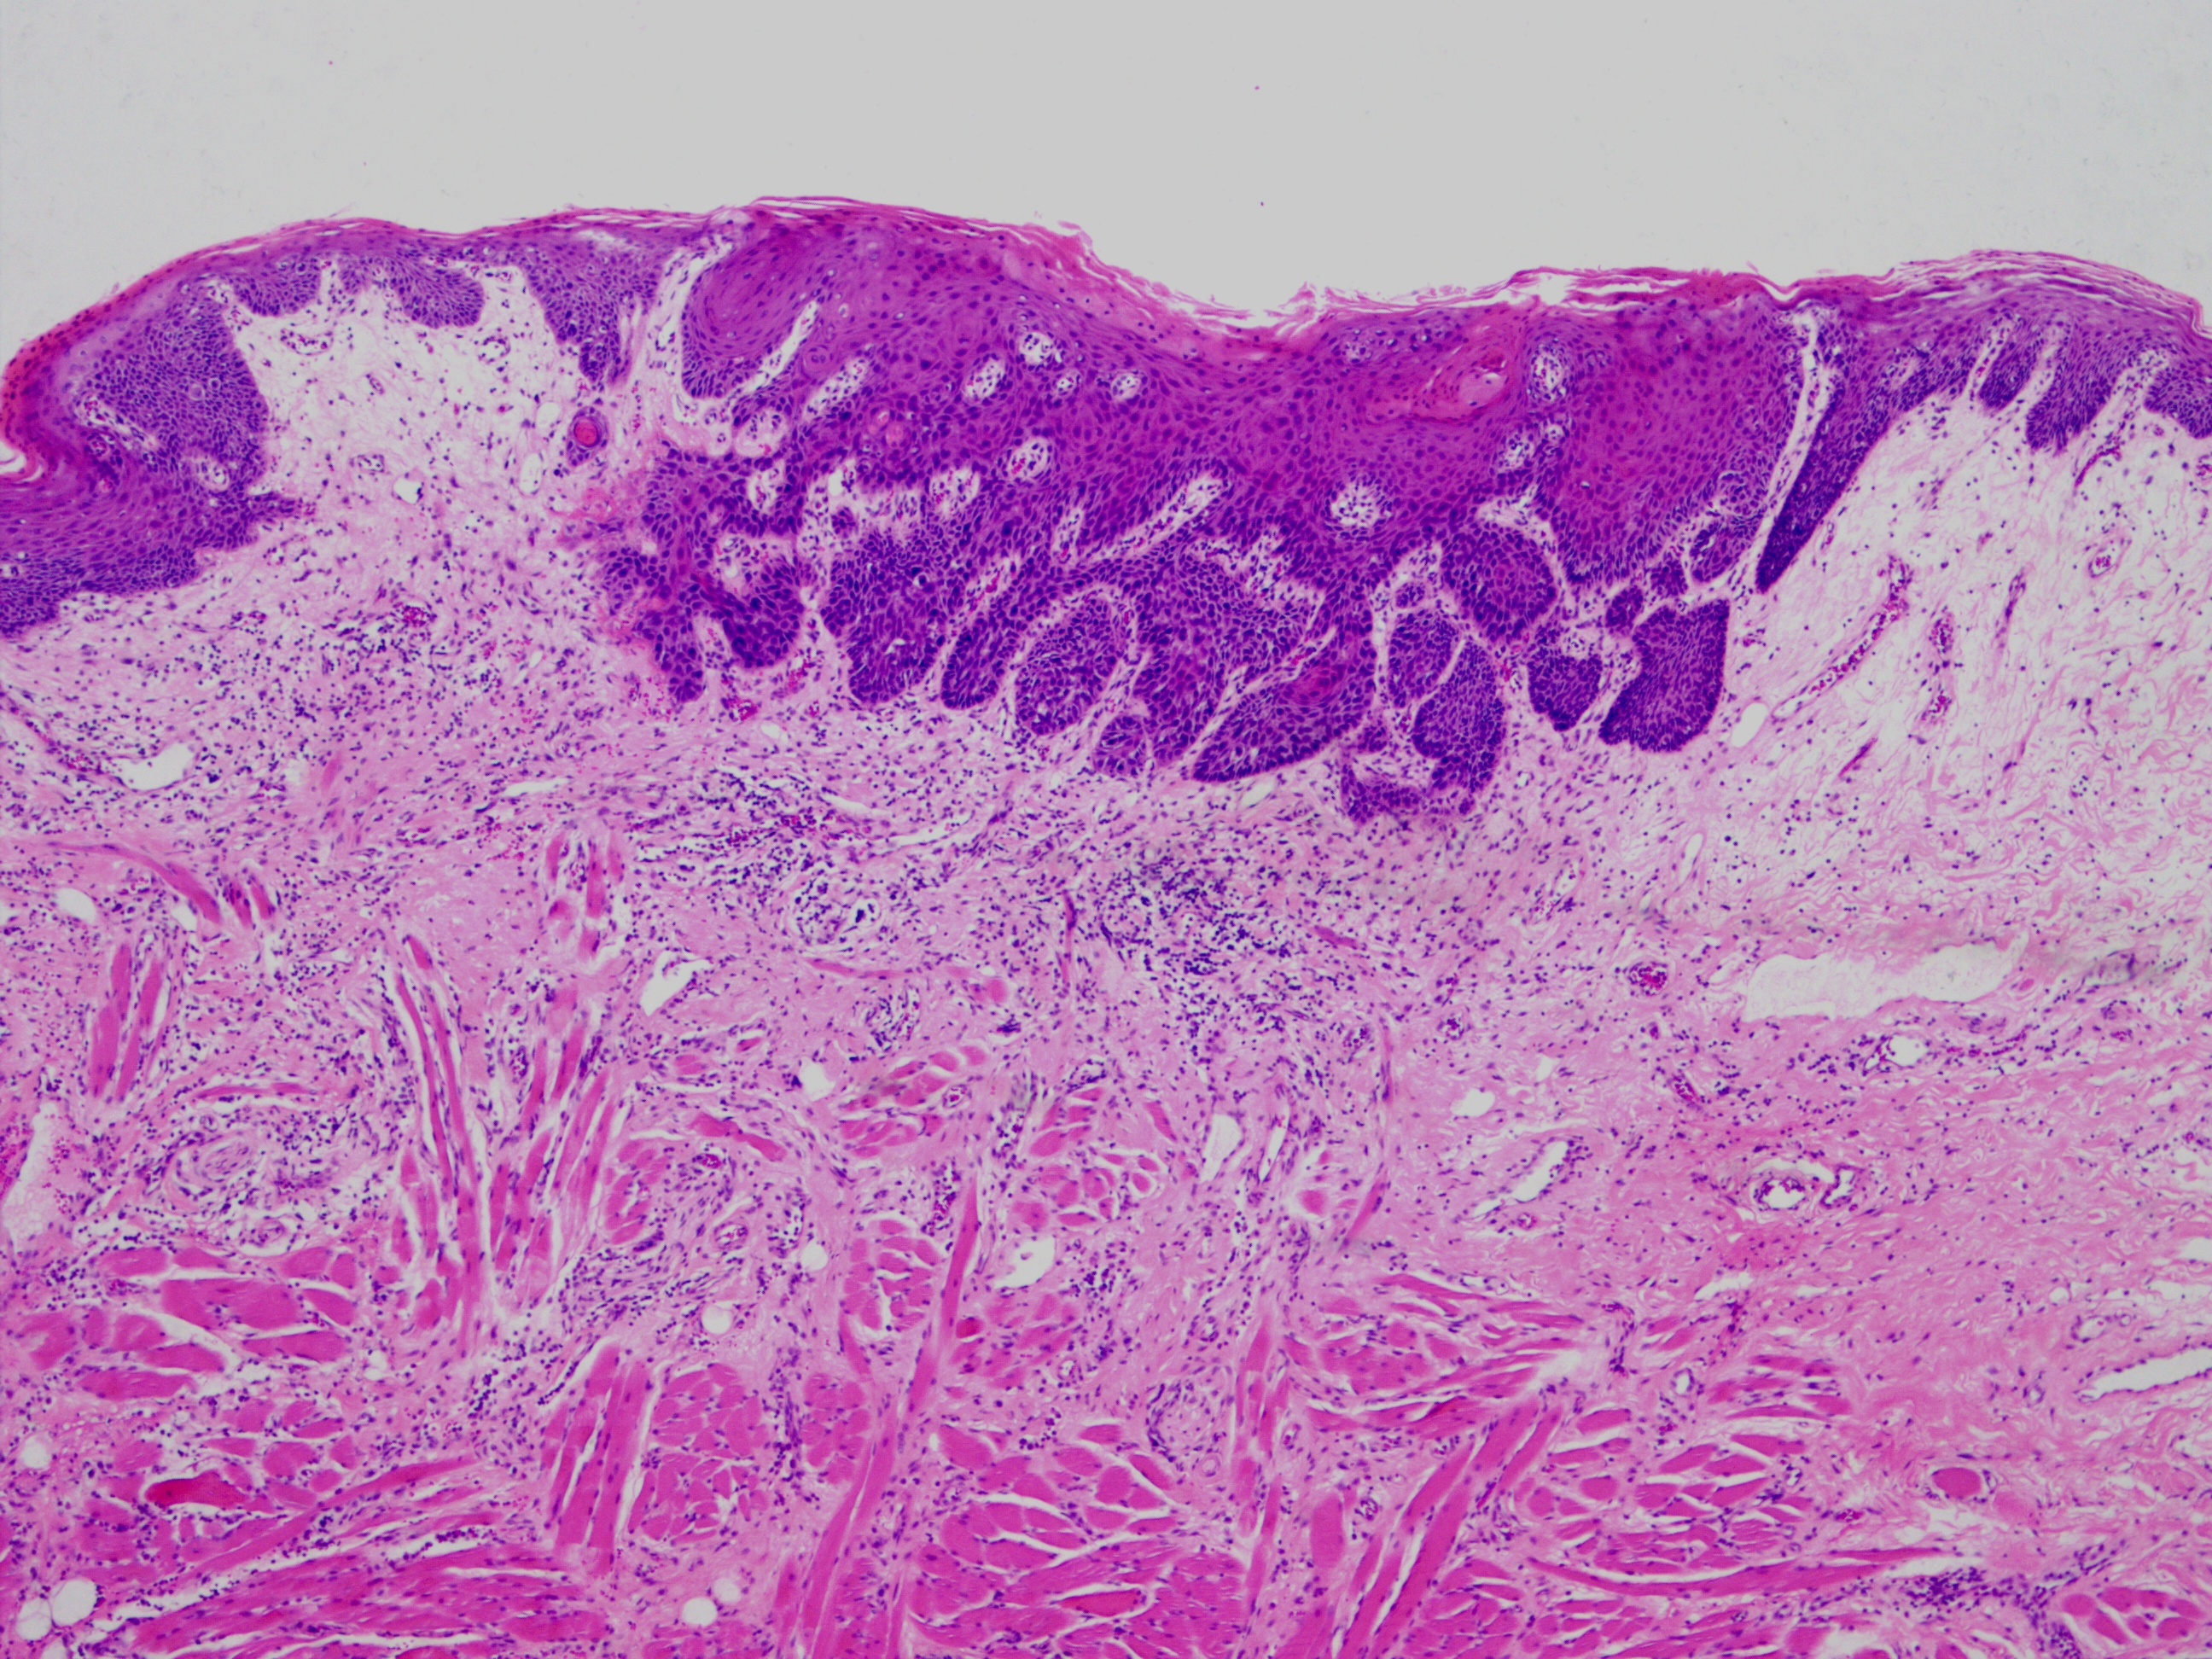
(H&E, original magnification x40)
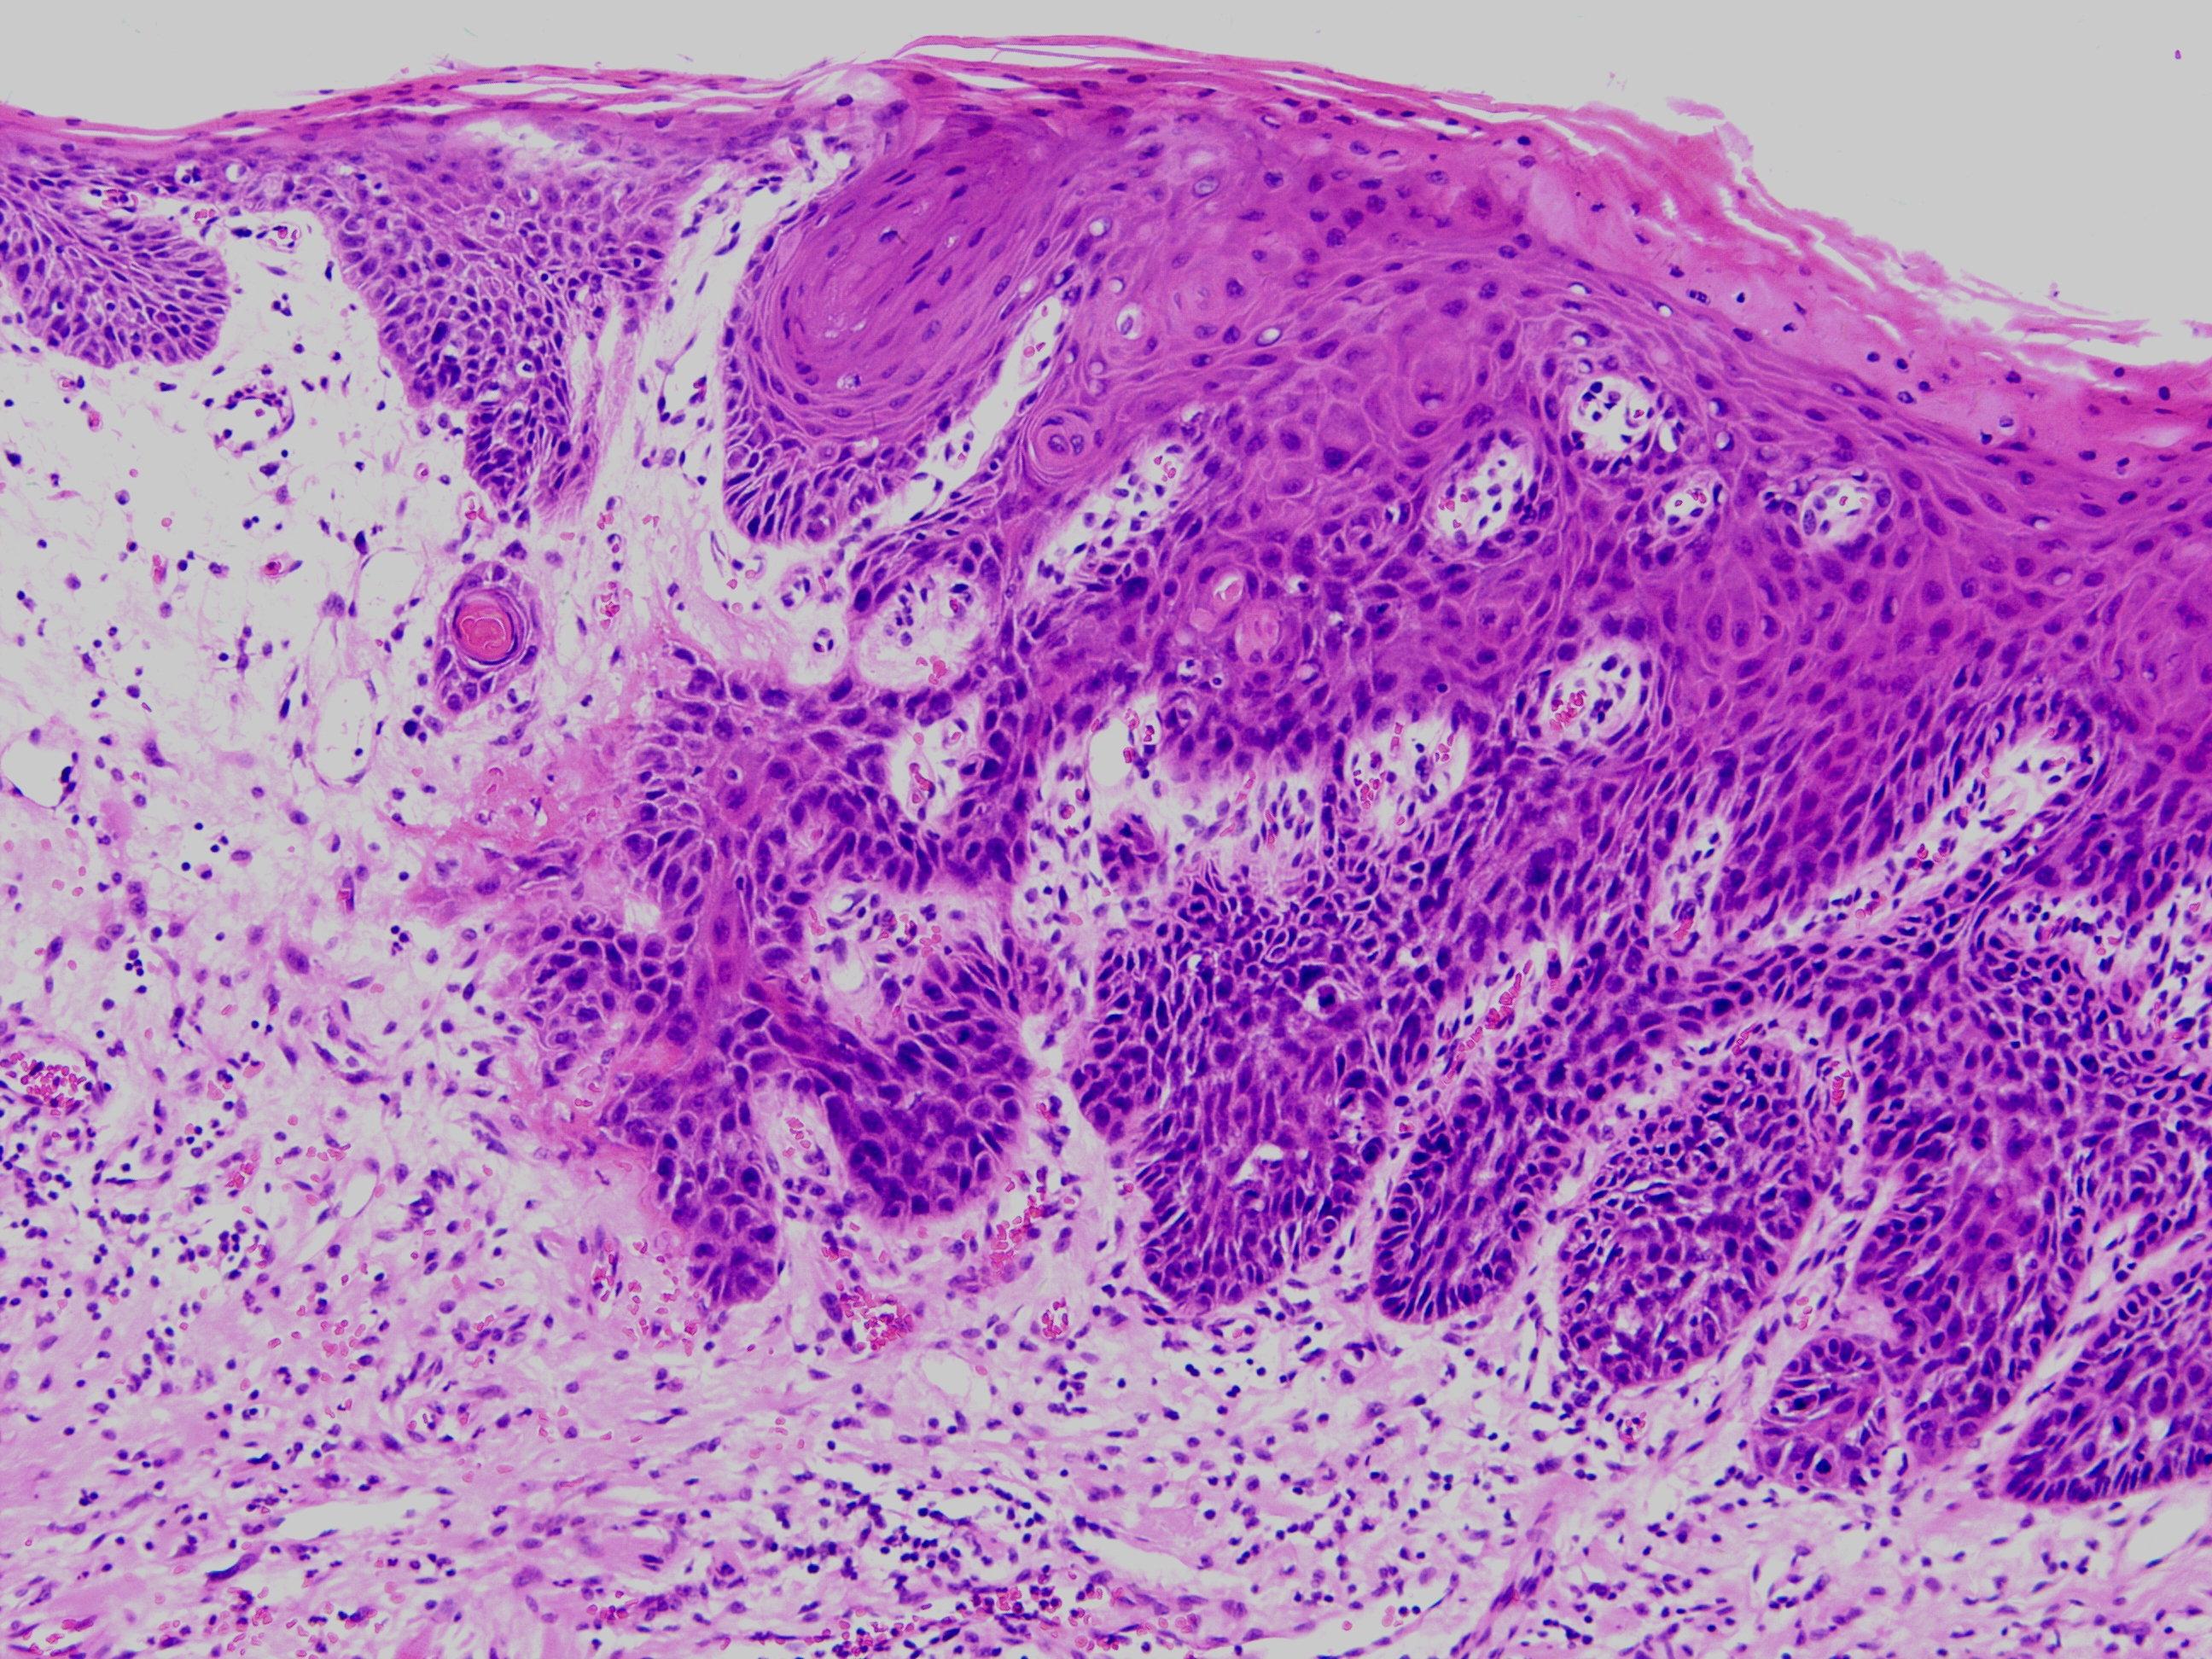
(H&E, original magnification x100)
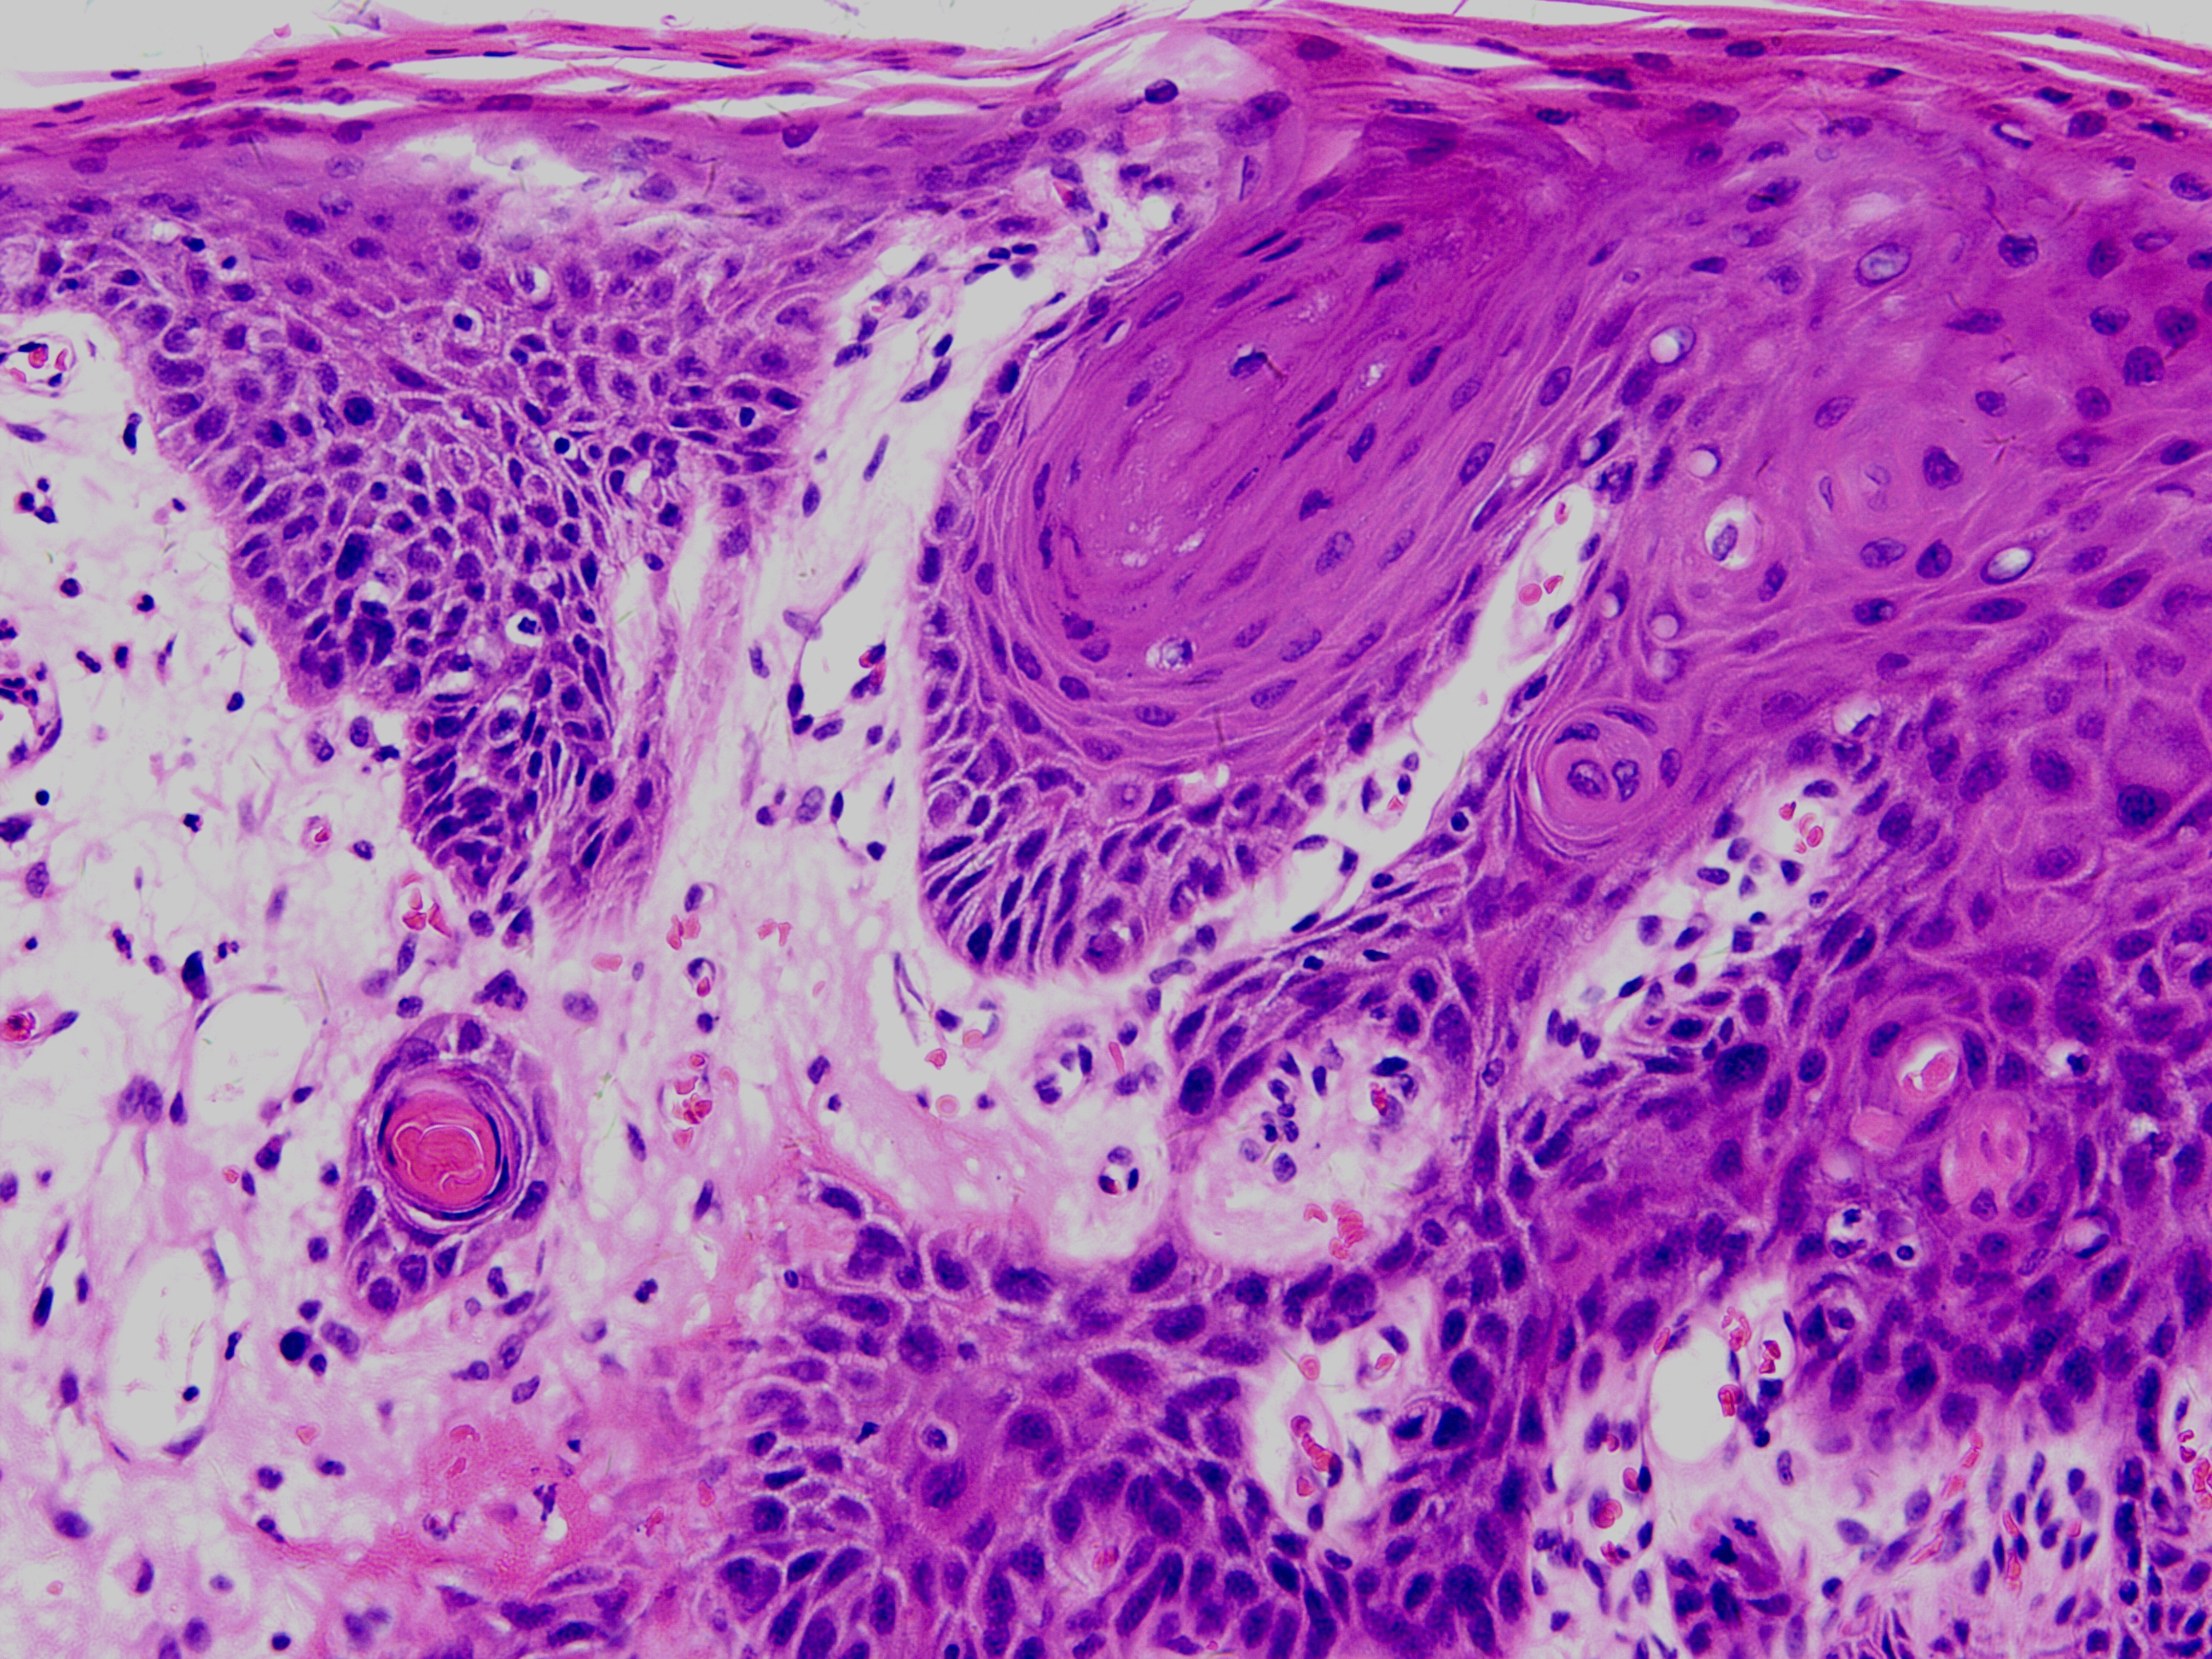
(H&E, original magnification x200)
Histology of a lesion of the tongue (H&E). The pathologist photographed the lesion.
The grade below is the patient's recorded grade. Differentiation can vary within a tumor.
The patient's tumor was reported as squamous cell carcinoma (SCC), well differentiated.